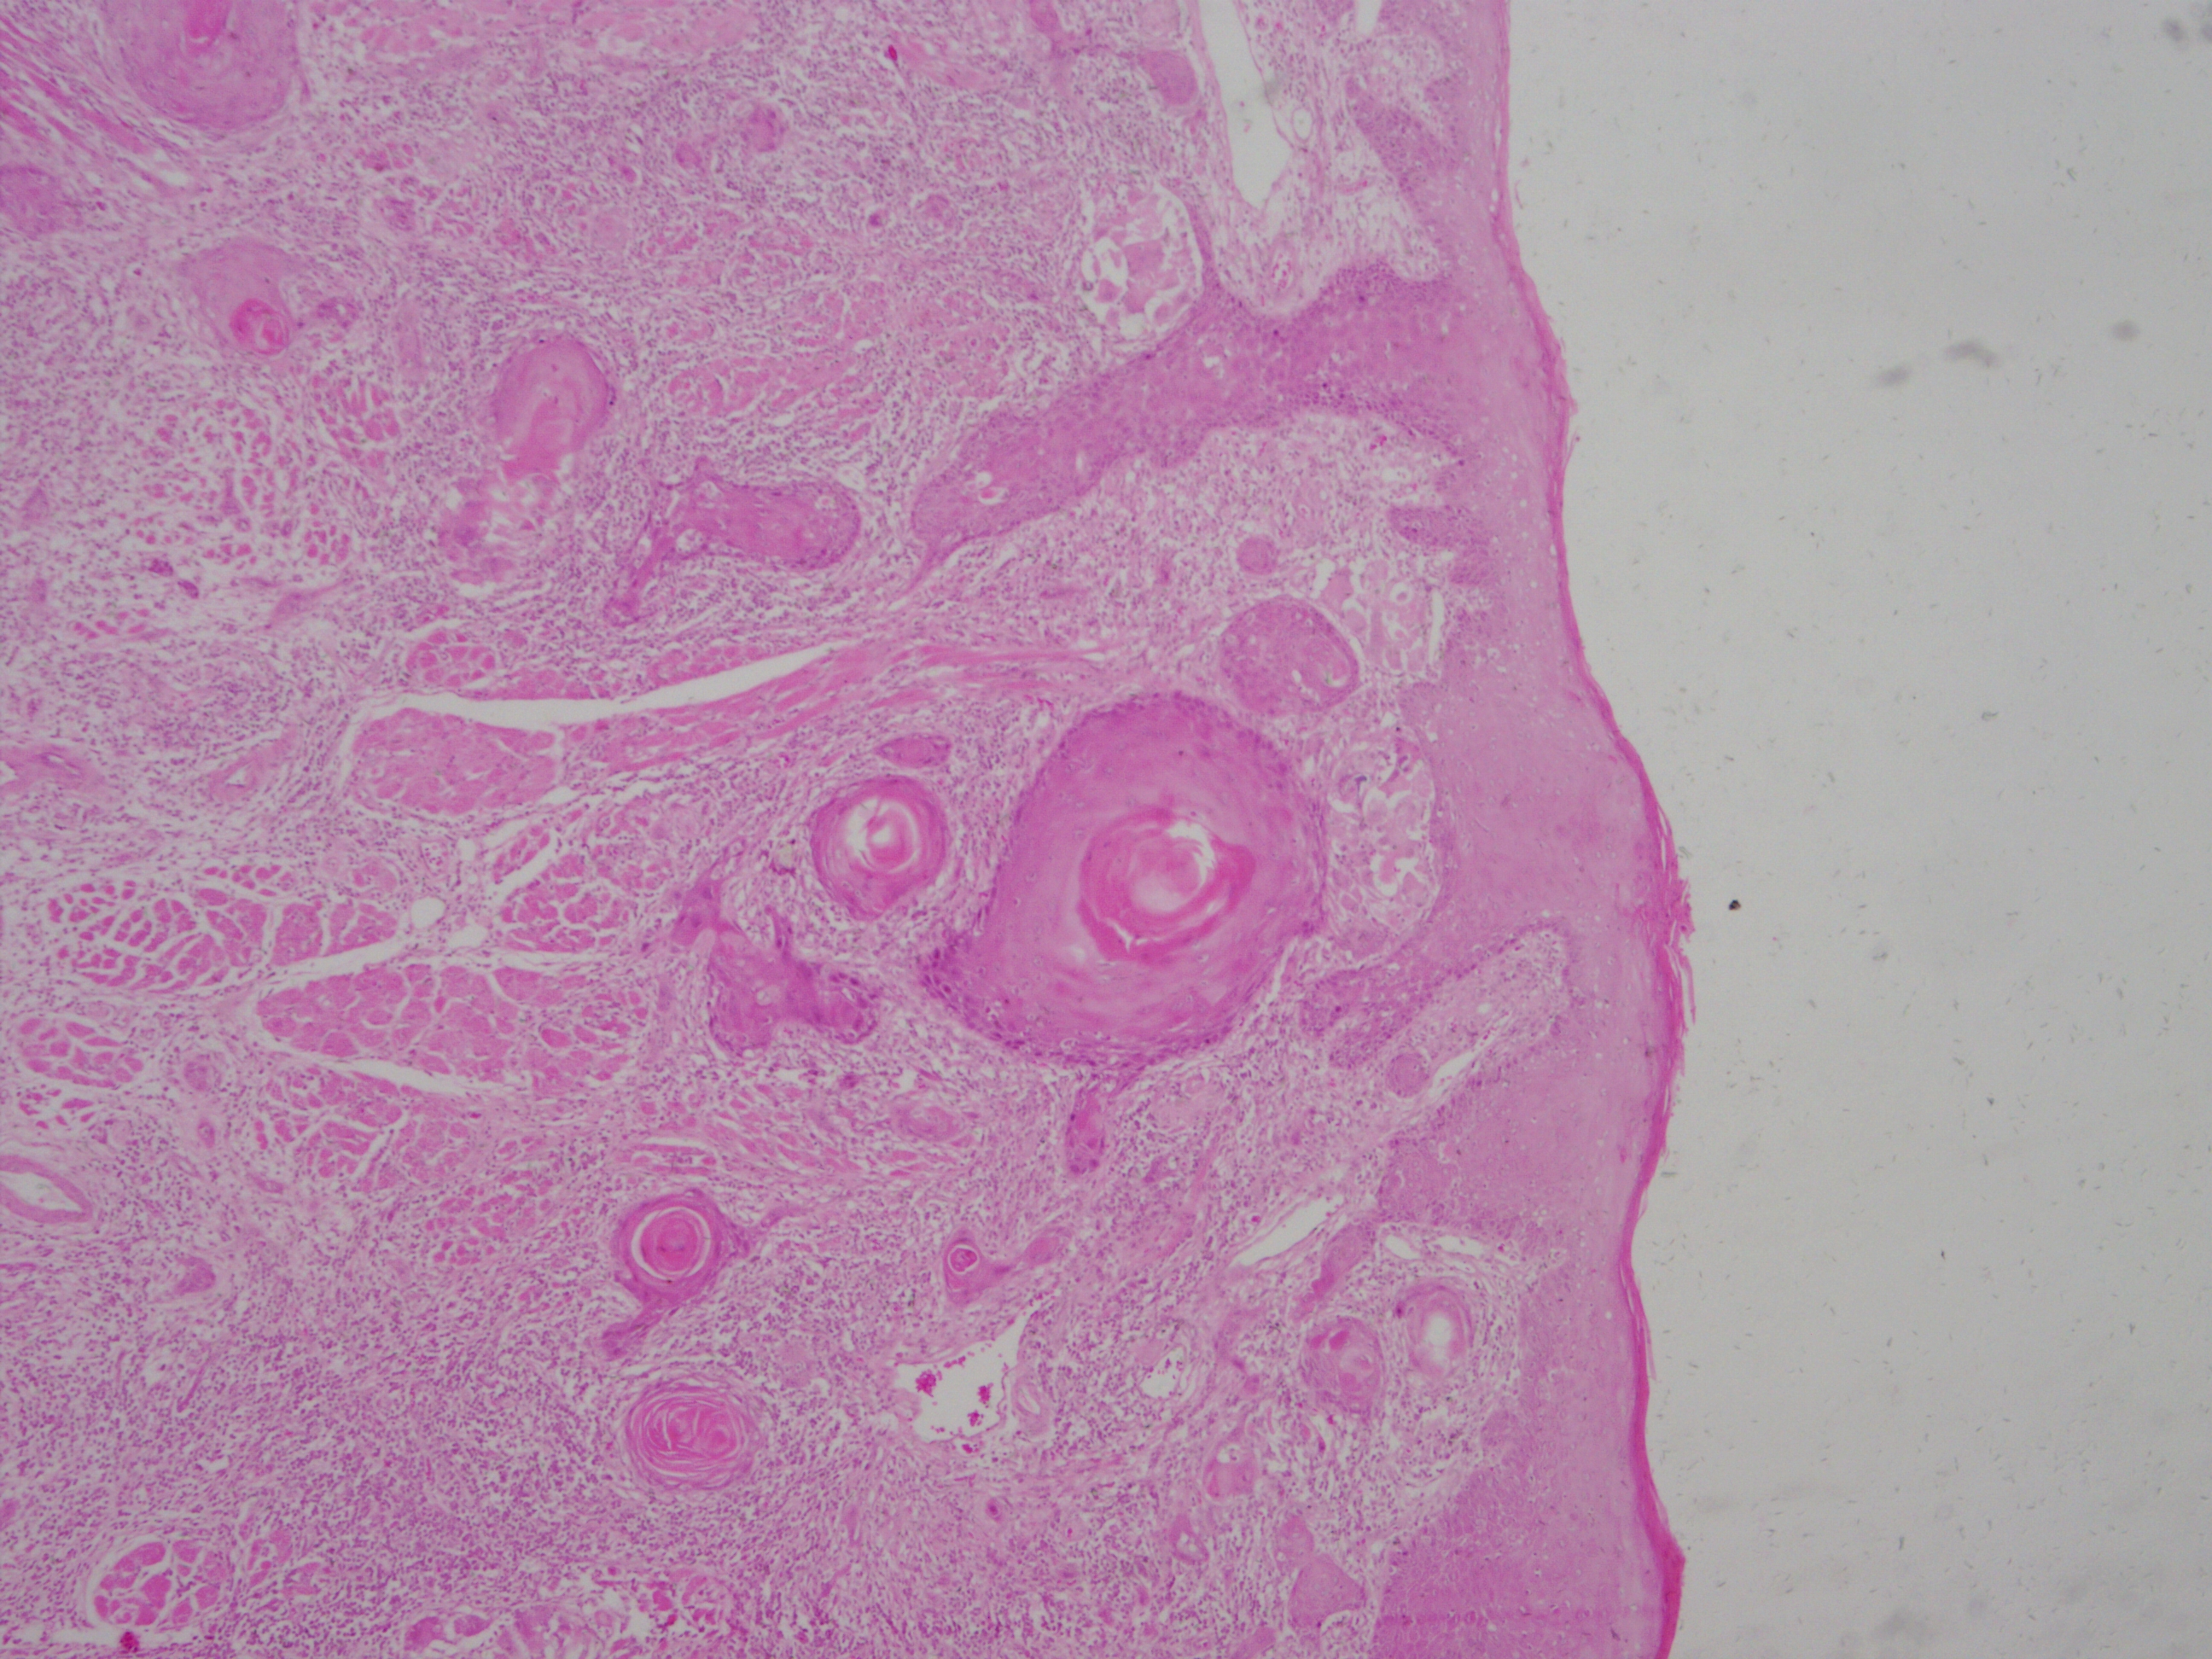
Above: original magnification ×40.
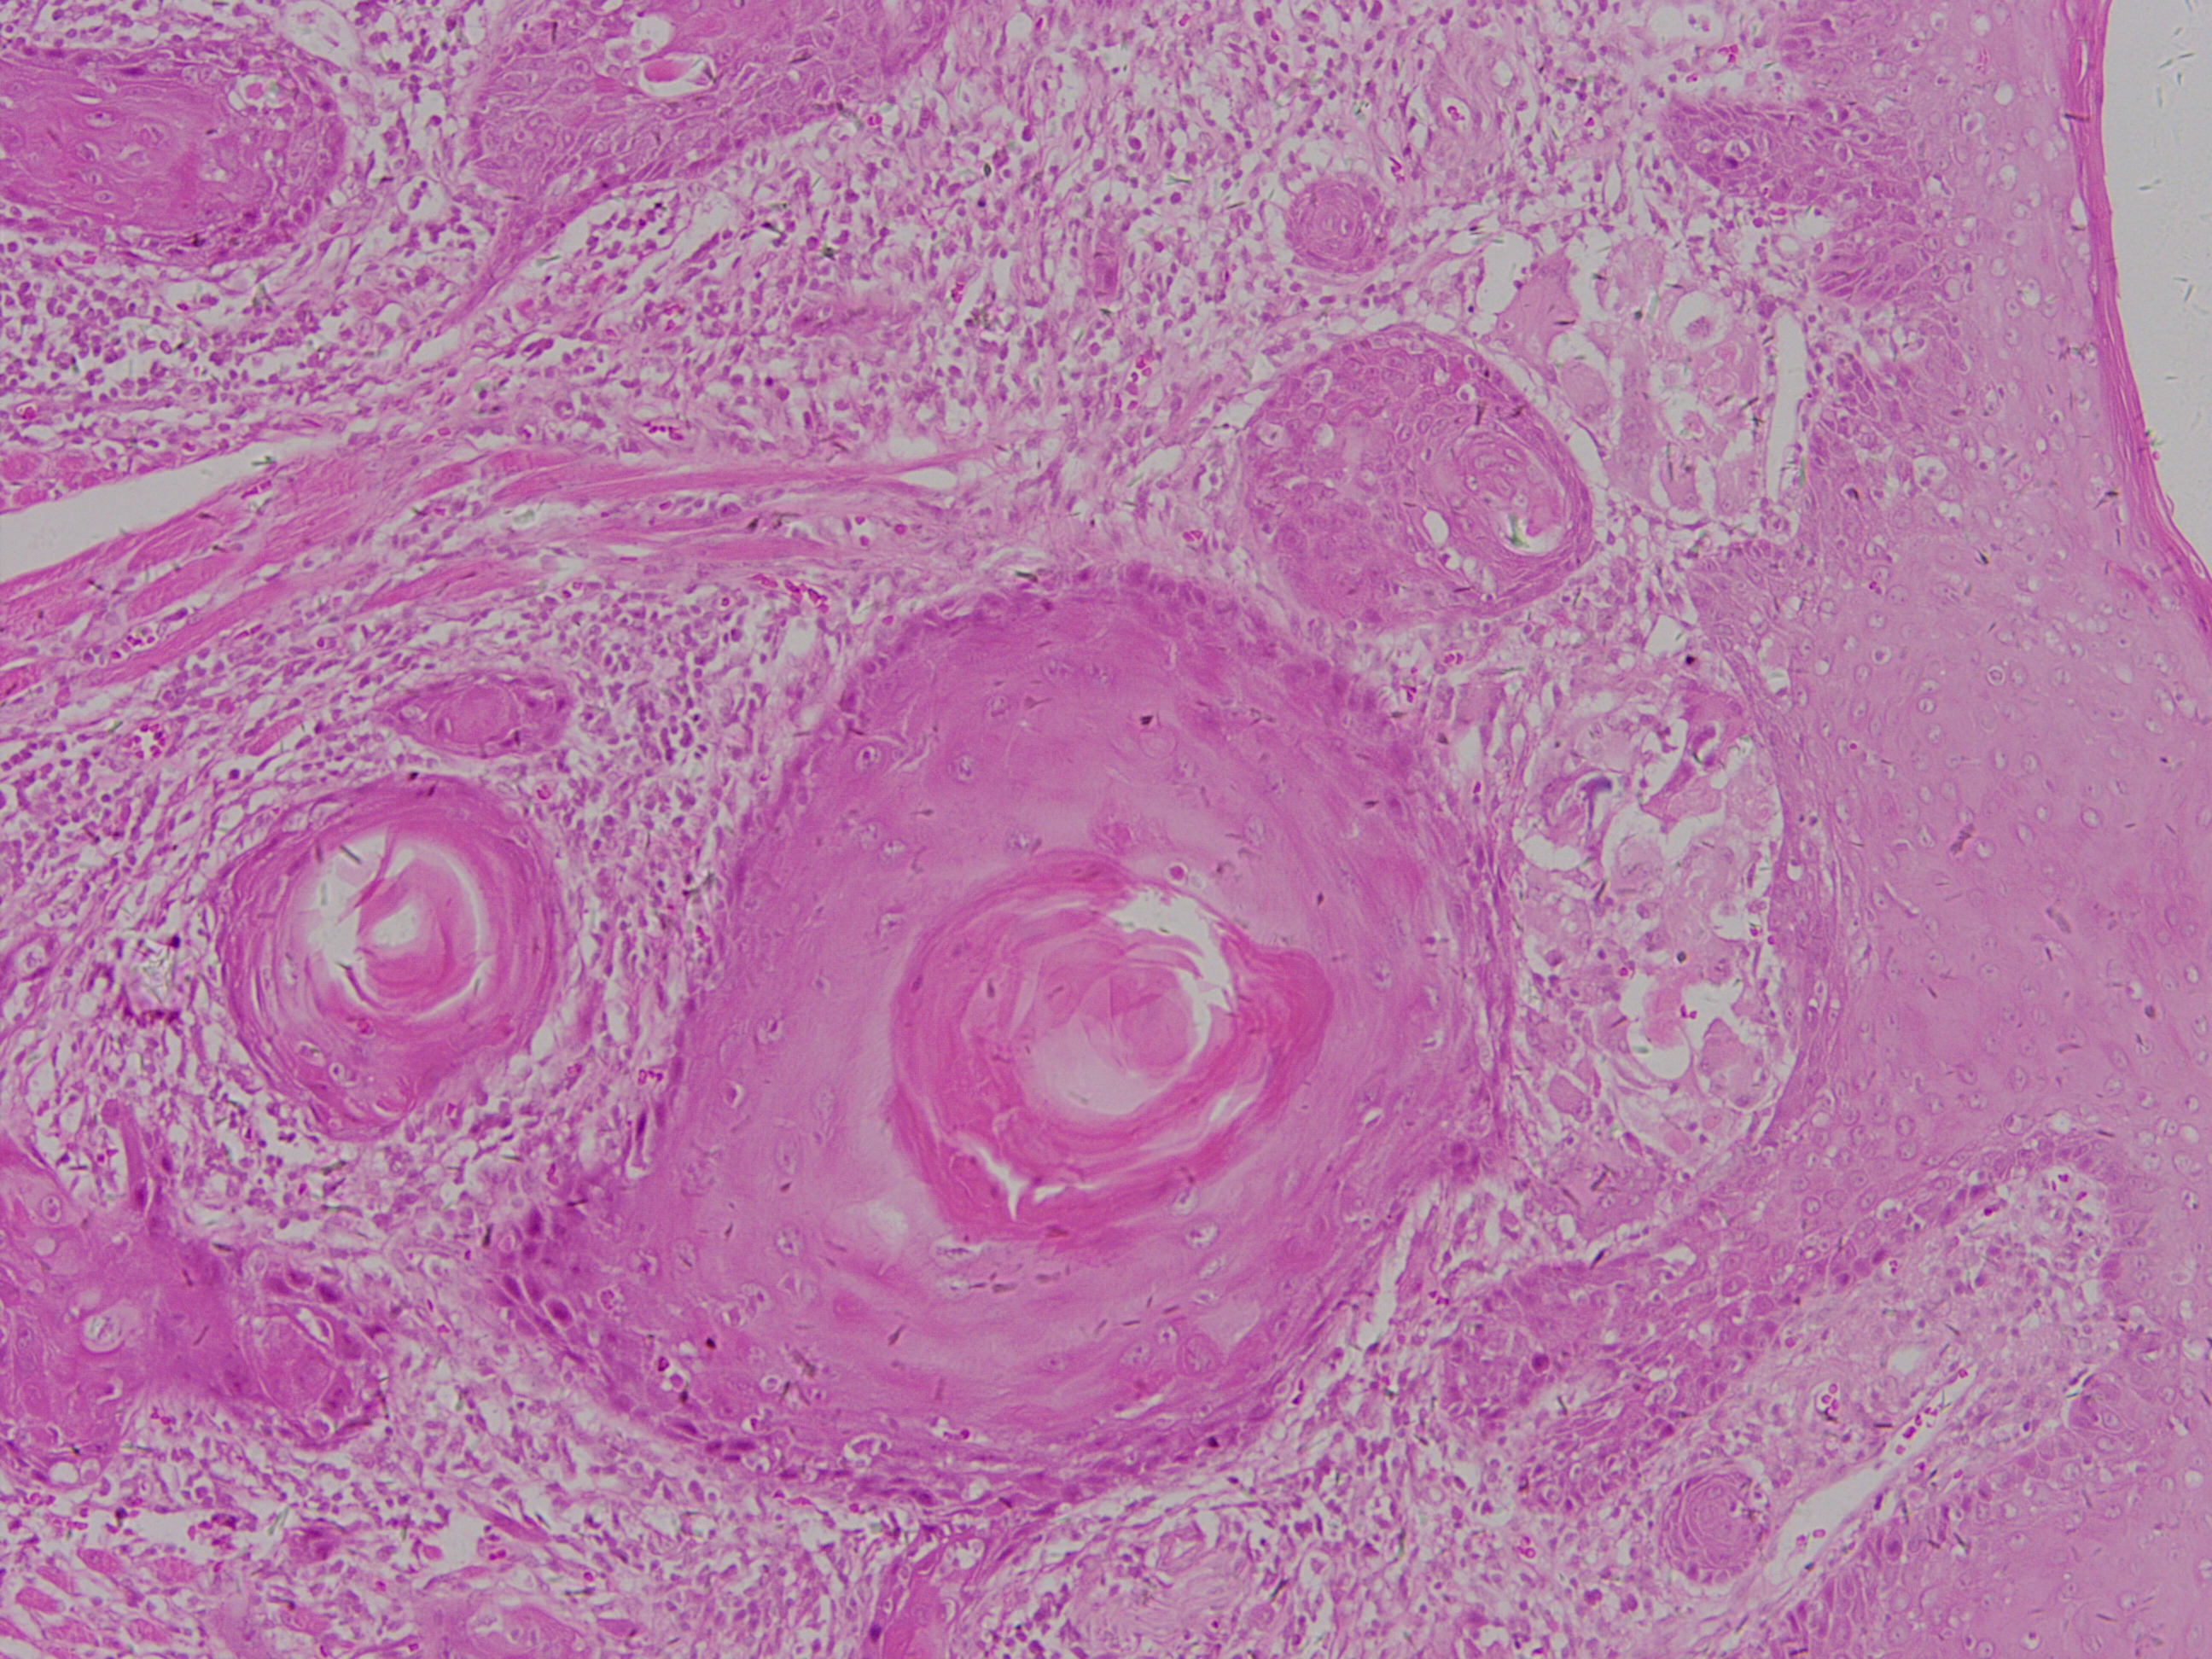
Above: original magnification ×100.
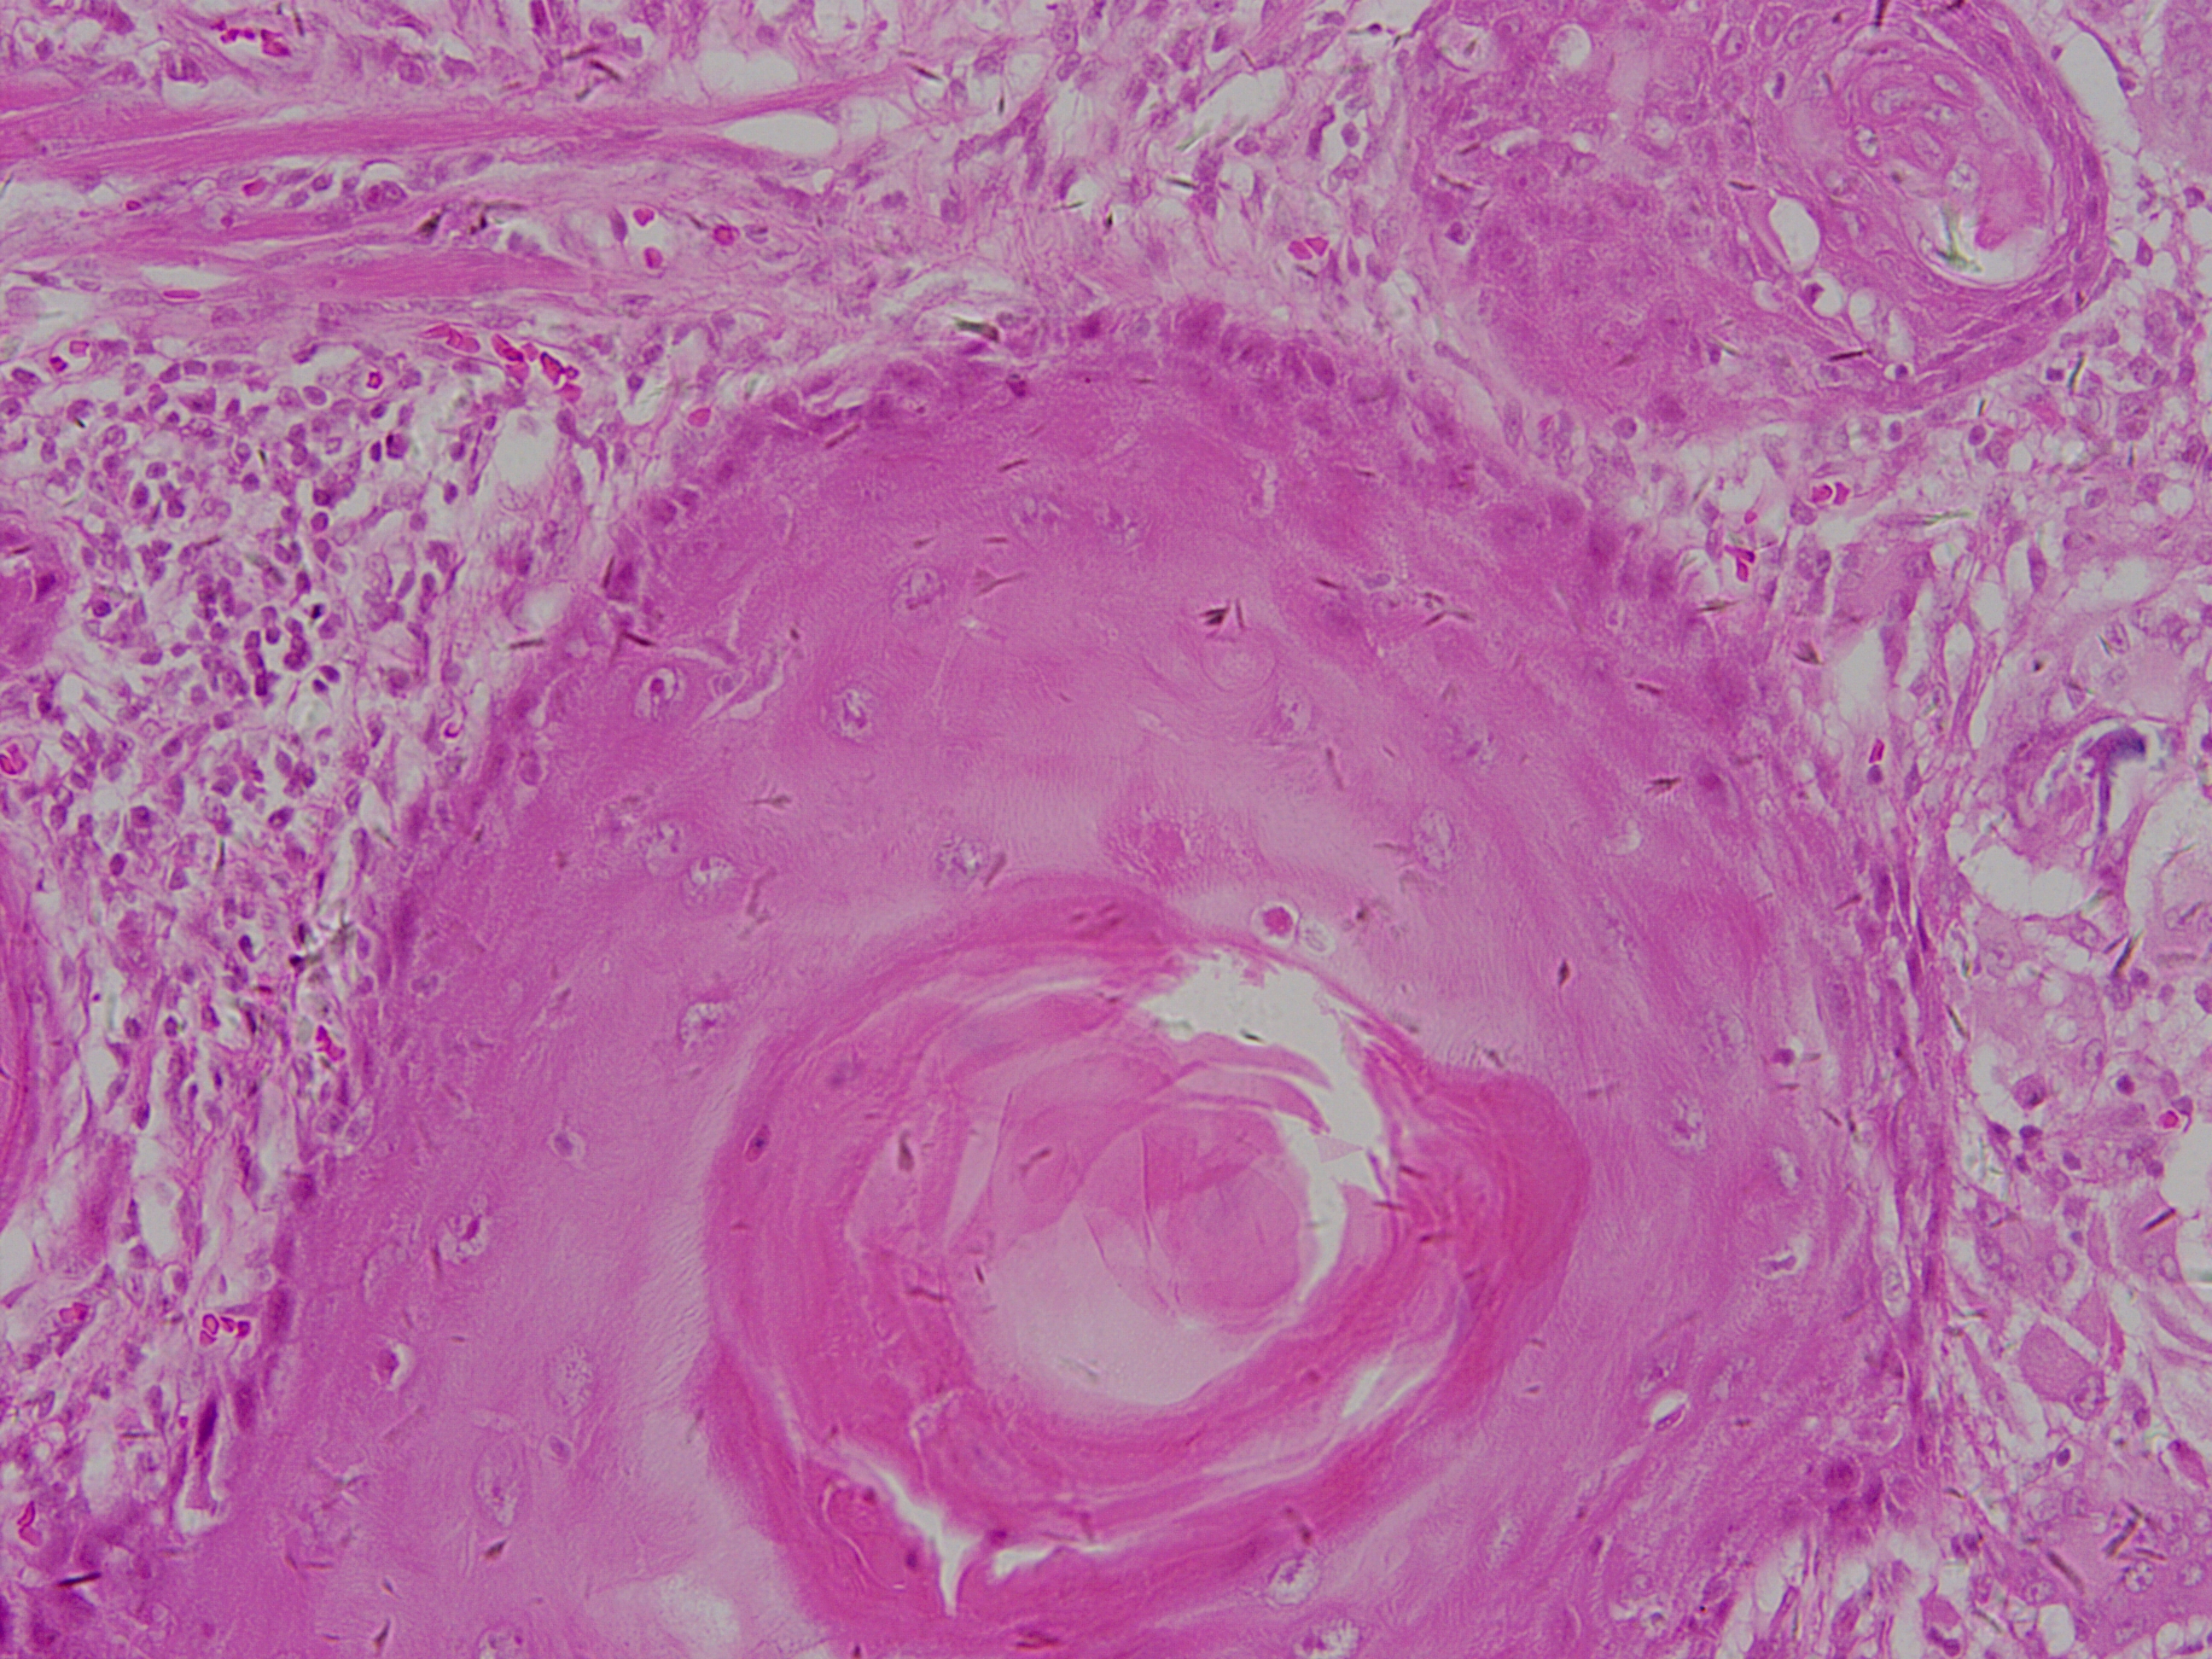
Above: original magnification ×200.
H&E section from the tongue showing the tumor.
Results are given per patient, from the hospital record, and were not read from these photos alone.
Pathology gave a diagnosis of squamous cell carcinoma (SCC), well differentiated. The record does not list perineural invasion (PNI), vascular invasion or regional lymph node metastasis. The record gives the resection margin as clear of tumor.